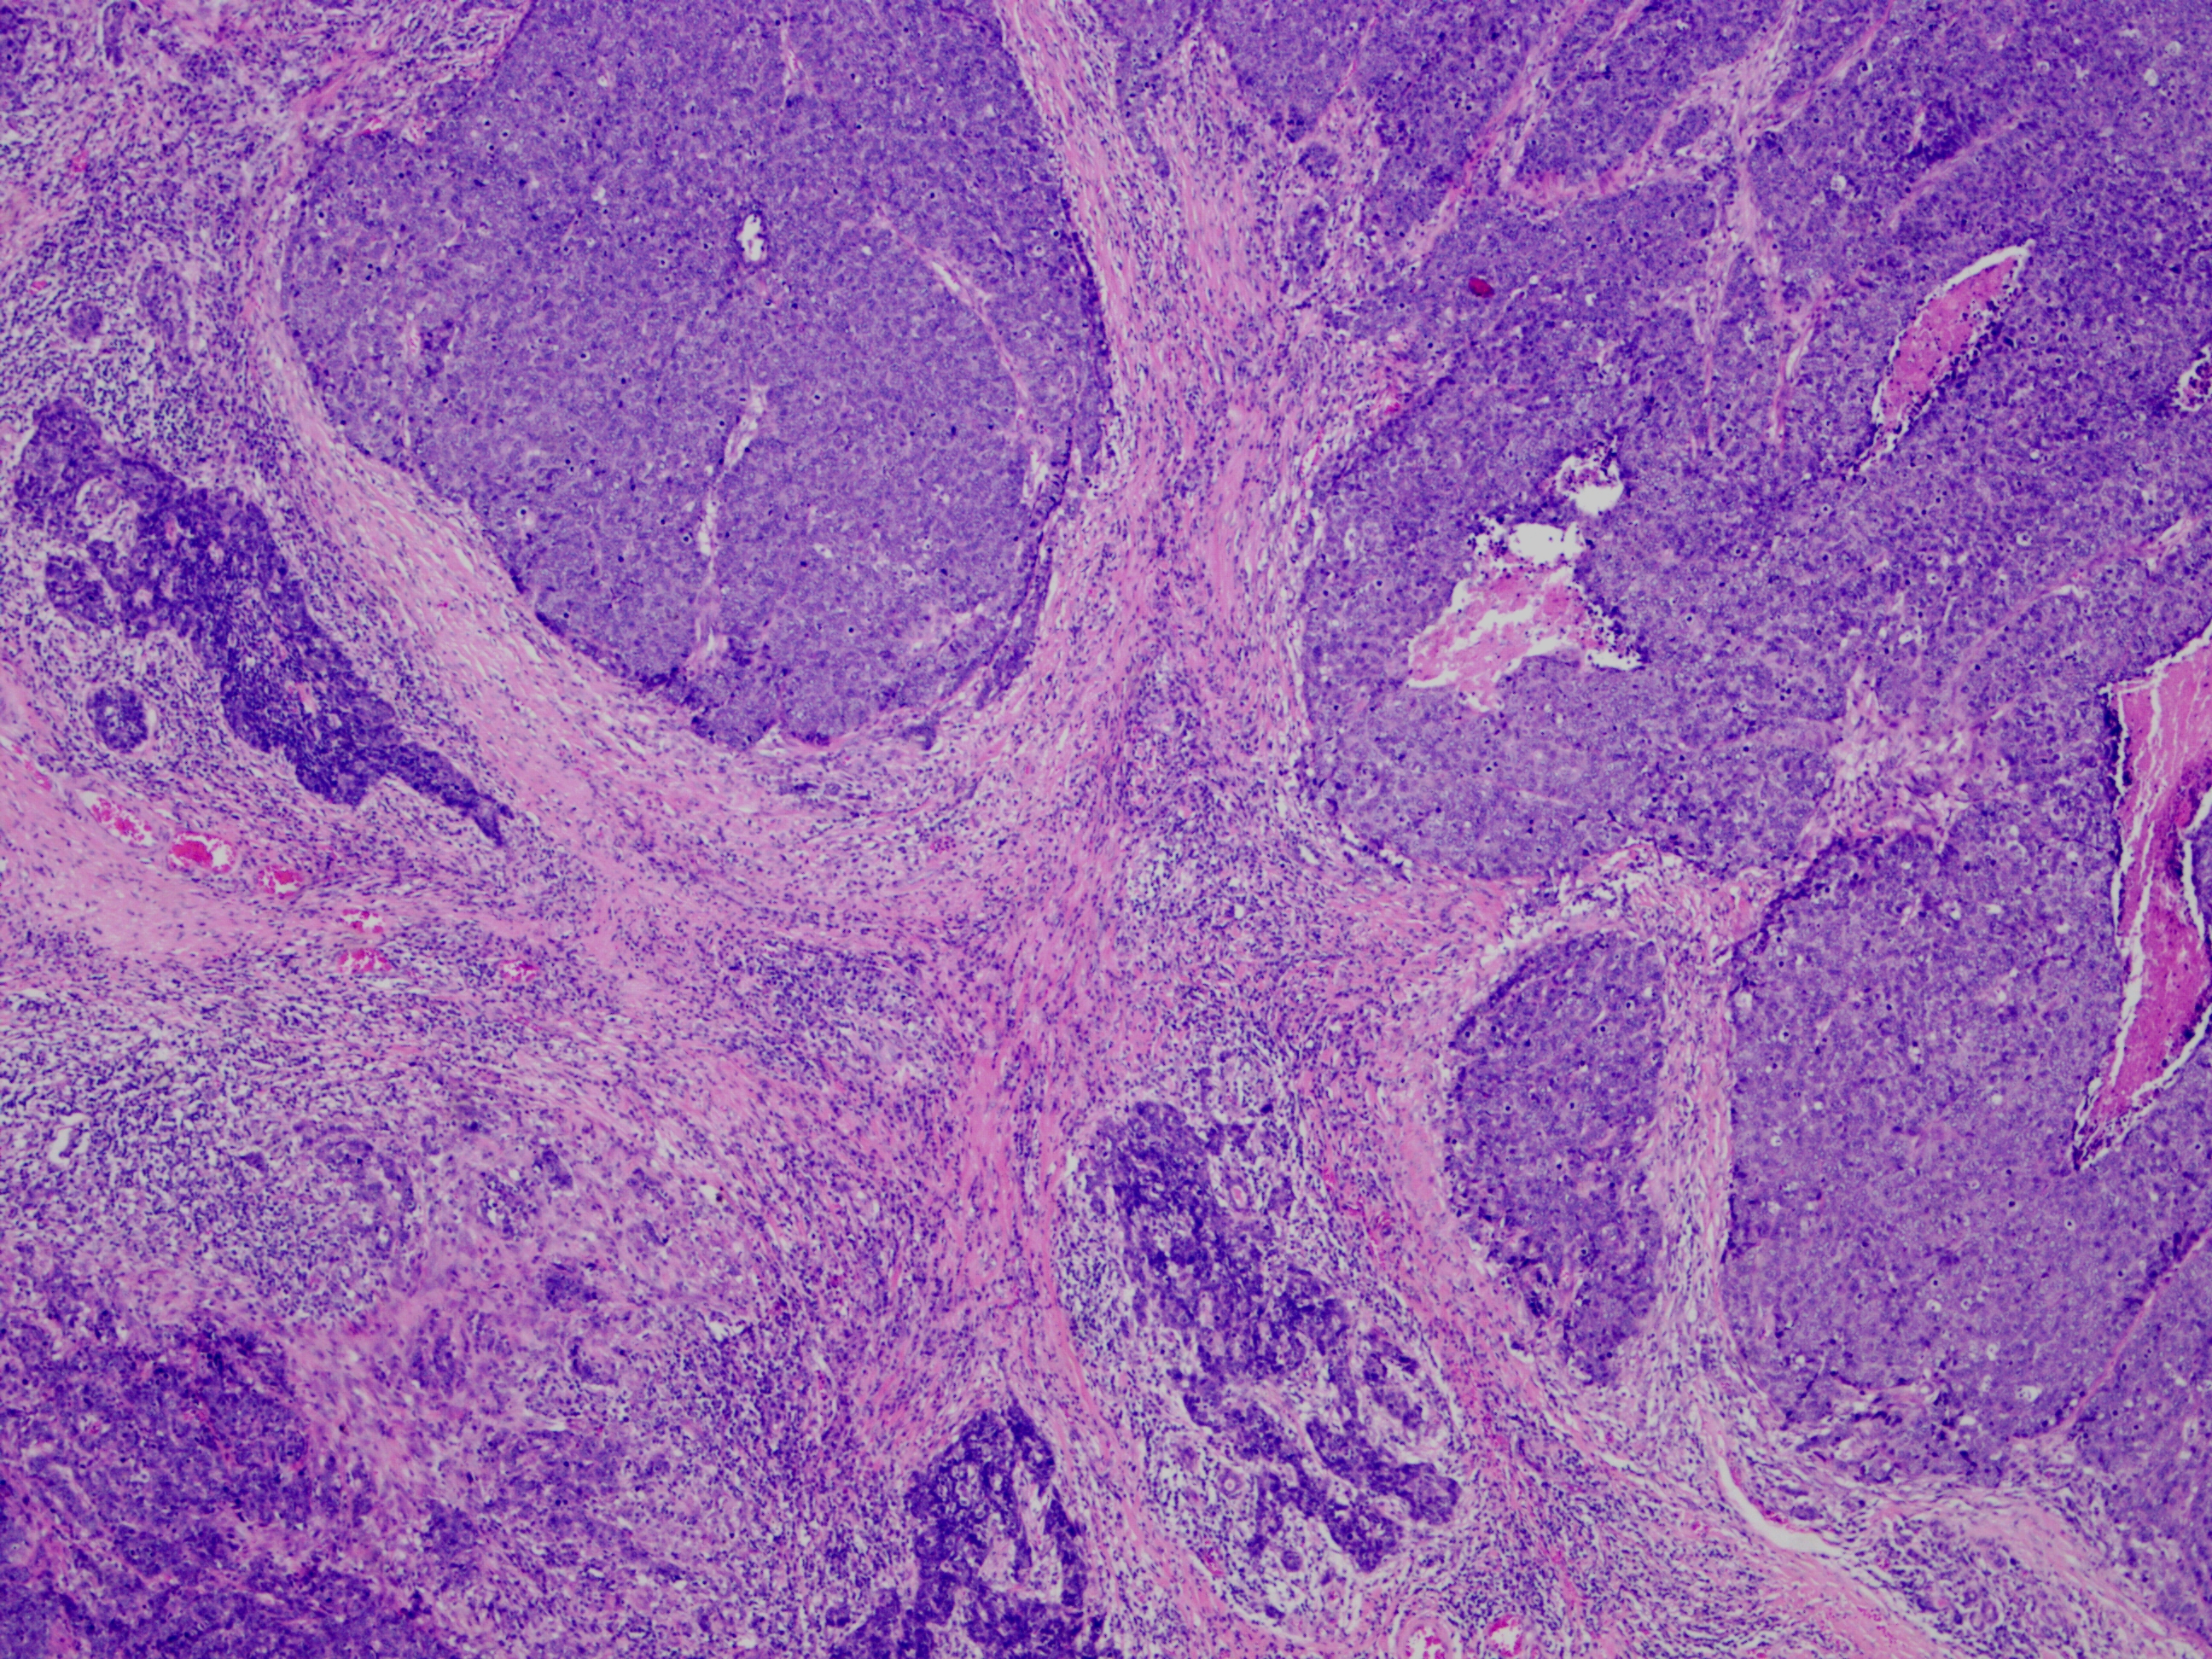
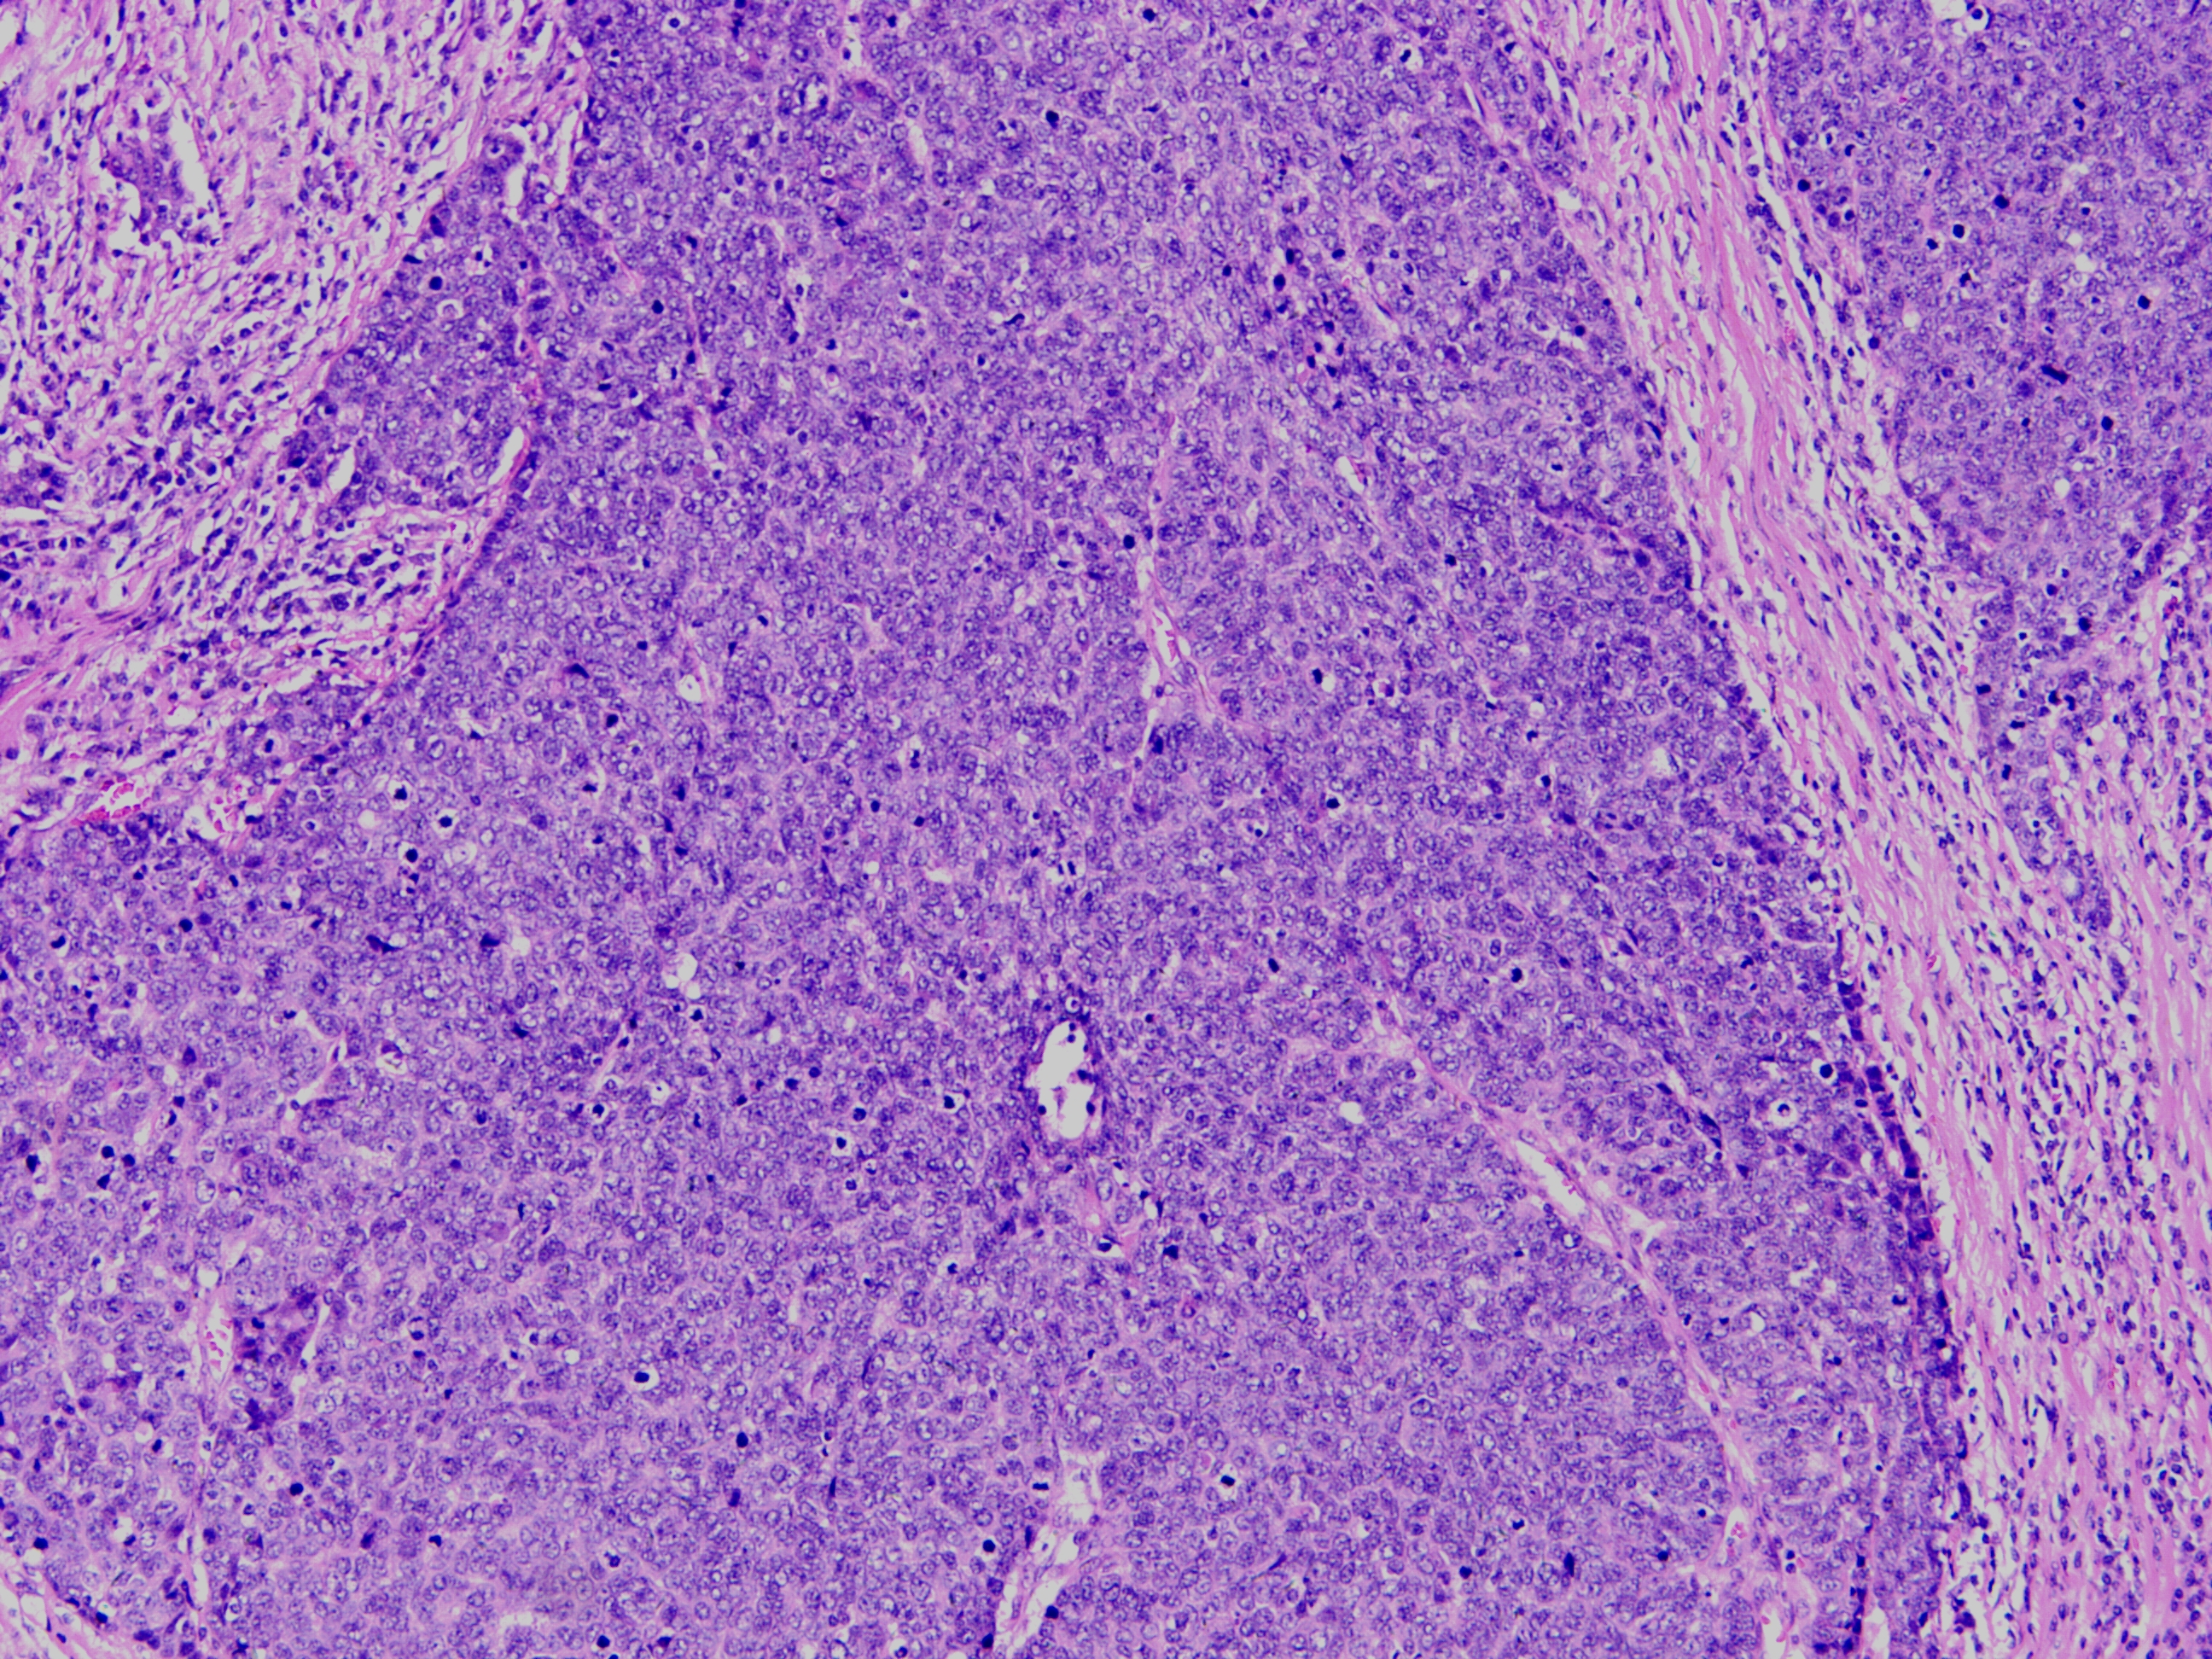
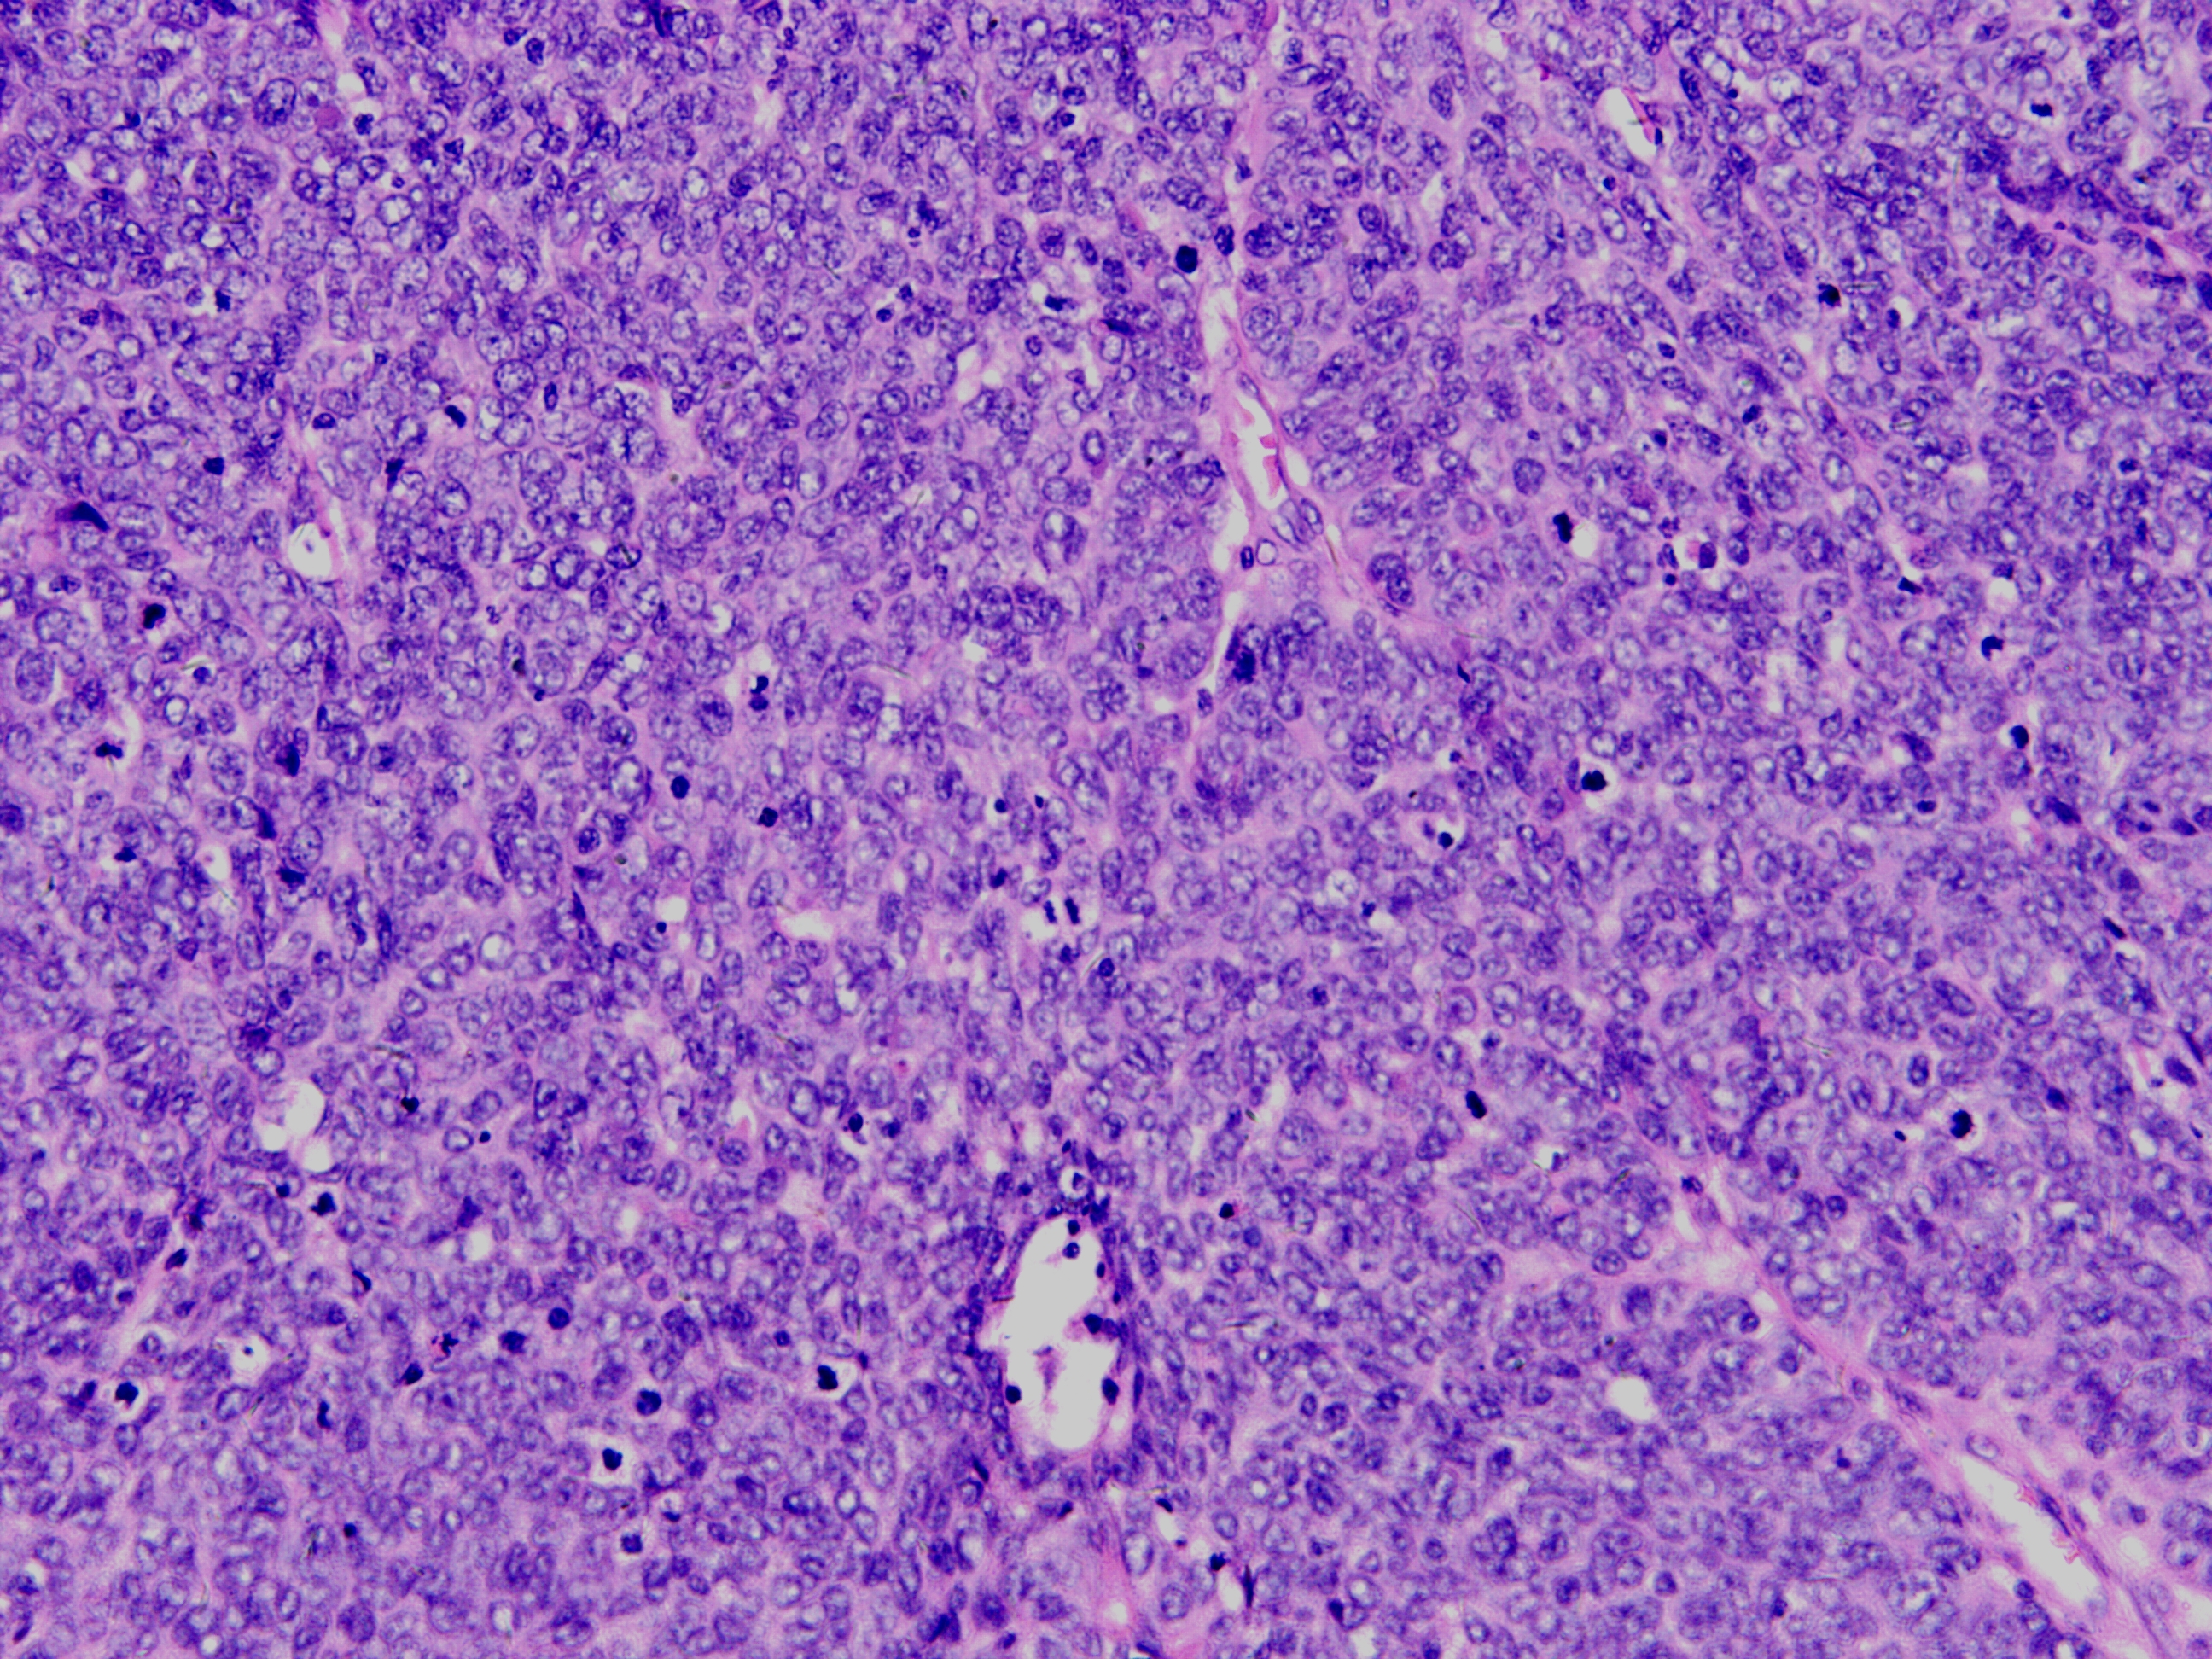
Formalin-fixed, paraffin-embedded tissue from the oropharynx or palate, stained with H&E; three views of one area from the central part of the tumor using 4x, 10x and 20x objectives, in that order.
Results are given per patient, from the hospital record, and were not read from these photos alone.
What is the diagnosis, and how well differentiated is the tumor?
Squamous cell carcinoma, poorly differentiated.
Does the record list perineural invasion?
No, none was recorded.
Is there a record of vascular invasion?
Yes.
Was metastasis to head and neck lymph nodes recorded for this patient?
Yes, this was recorded.
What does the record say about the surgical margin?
Clear of tumor.